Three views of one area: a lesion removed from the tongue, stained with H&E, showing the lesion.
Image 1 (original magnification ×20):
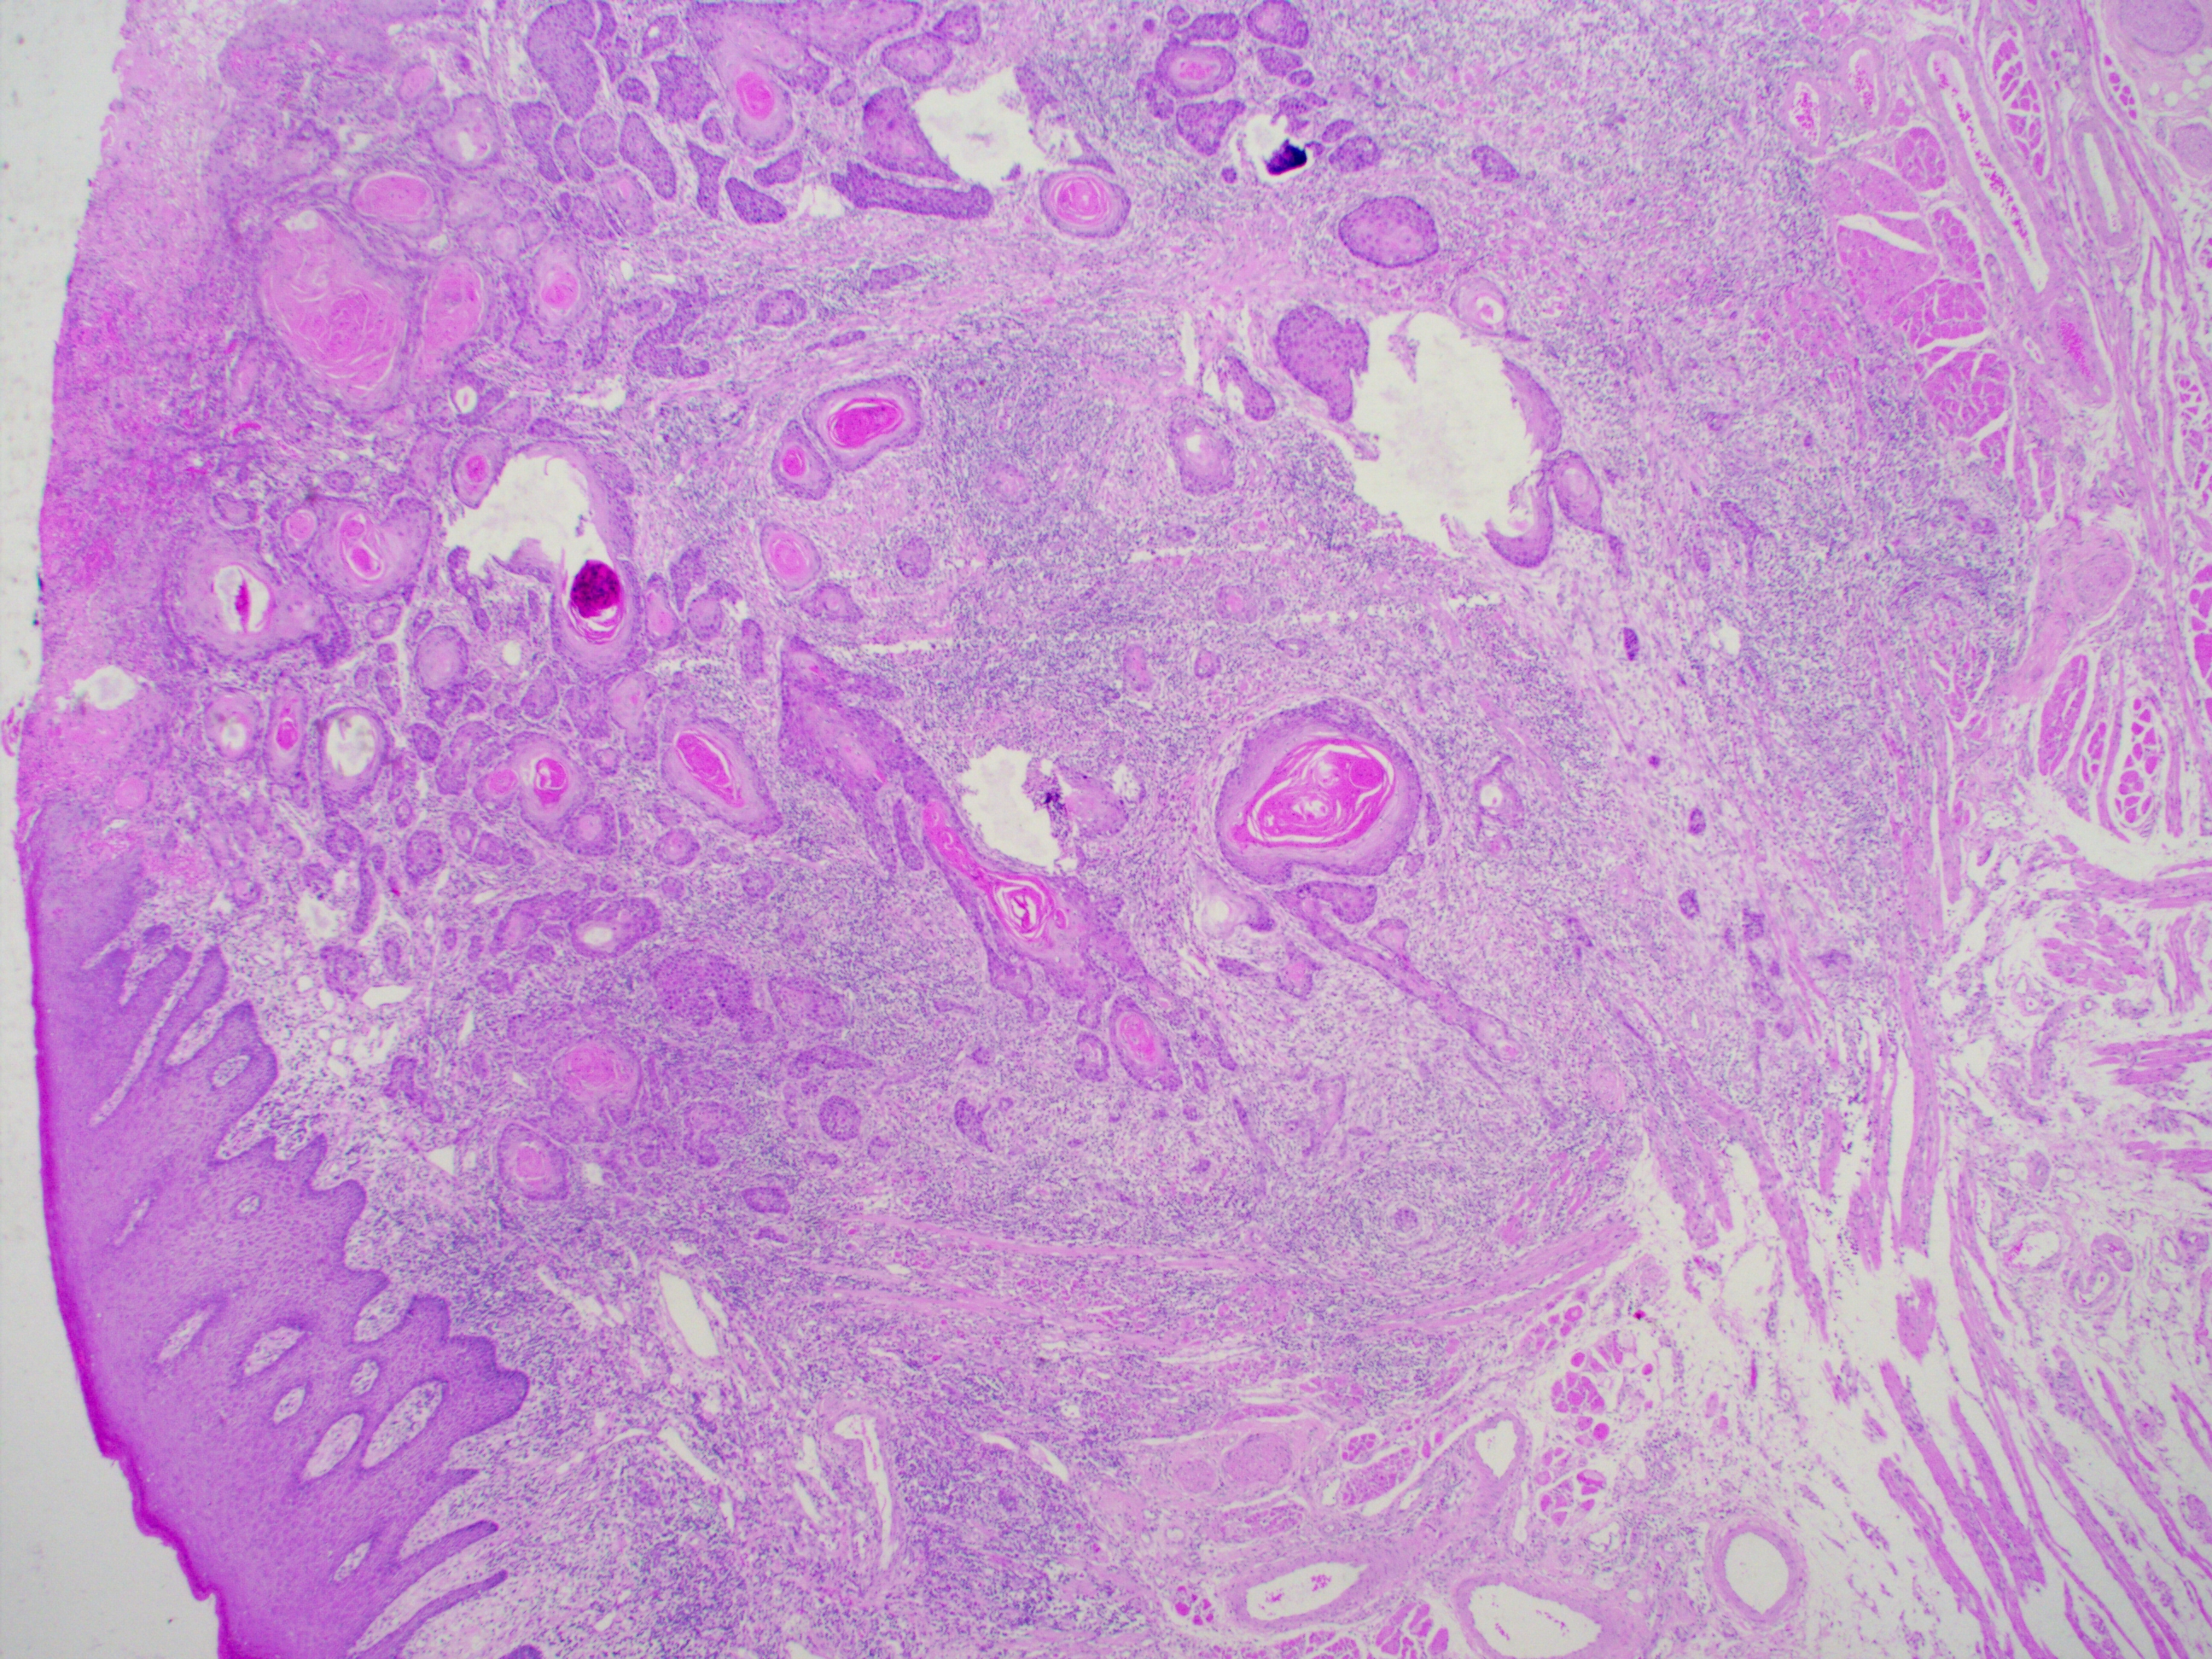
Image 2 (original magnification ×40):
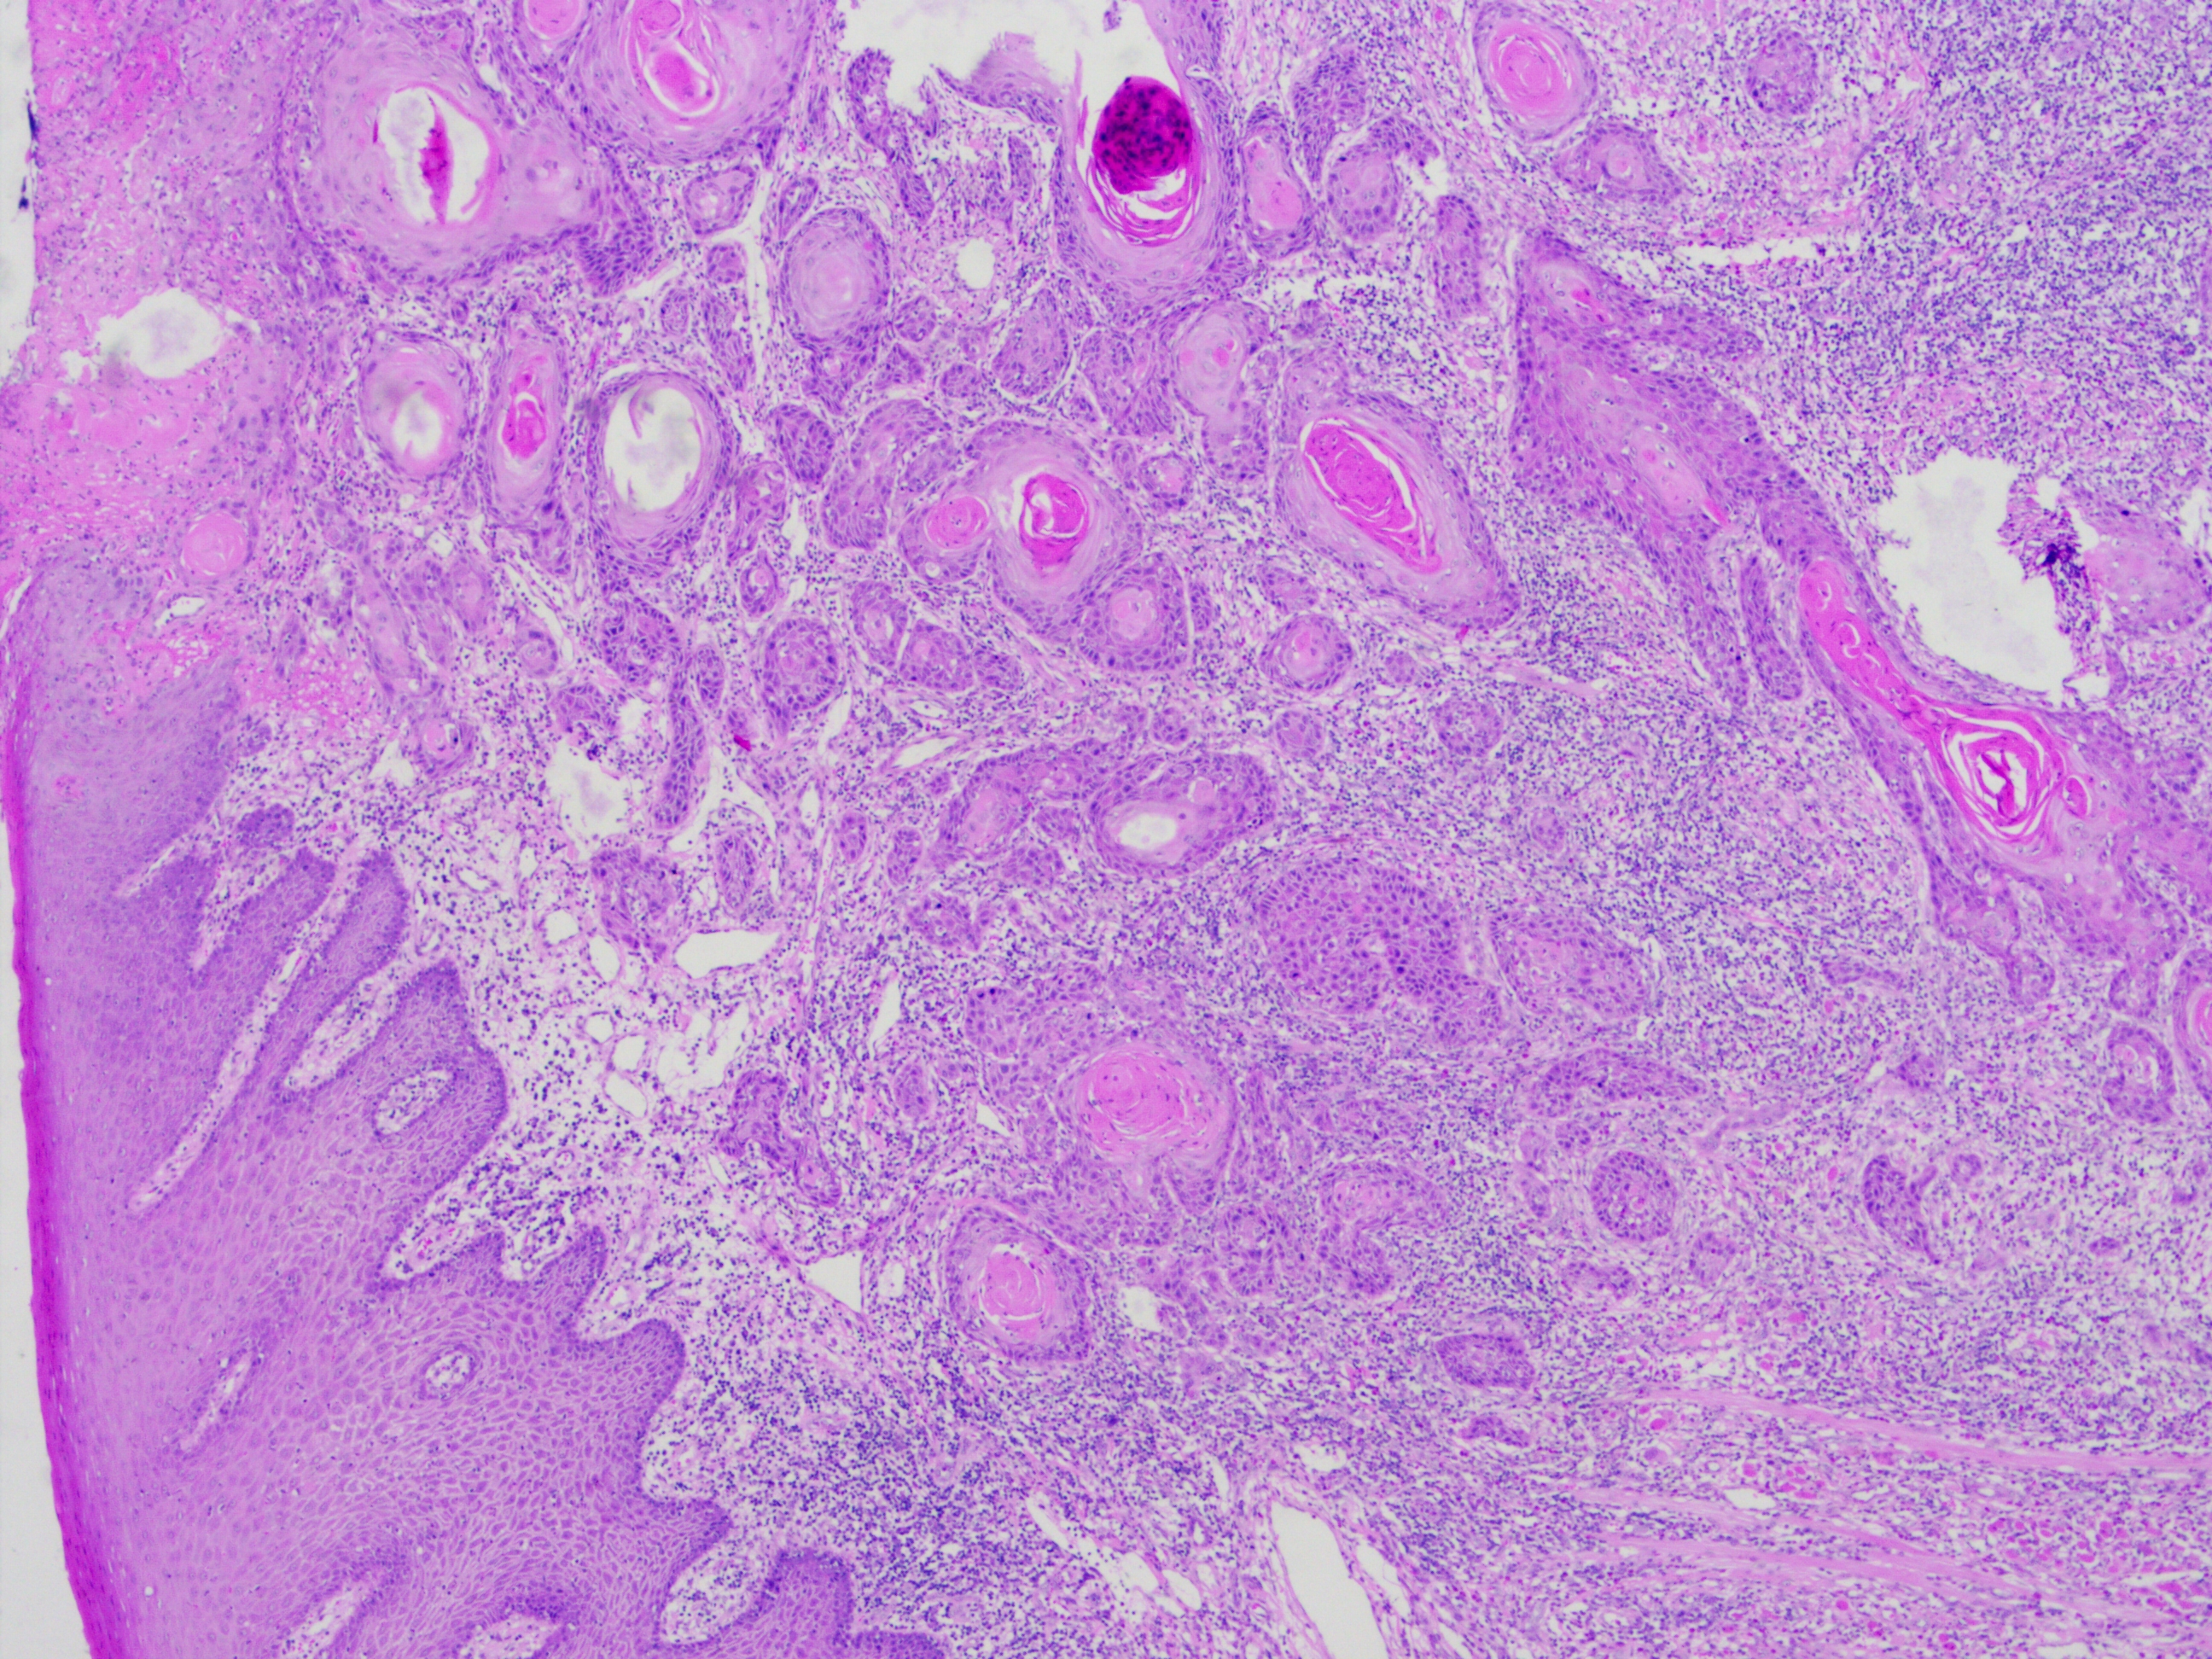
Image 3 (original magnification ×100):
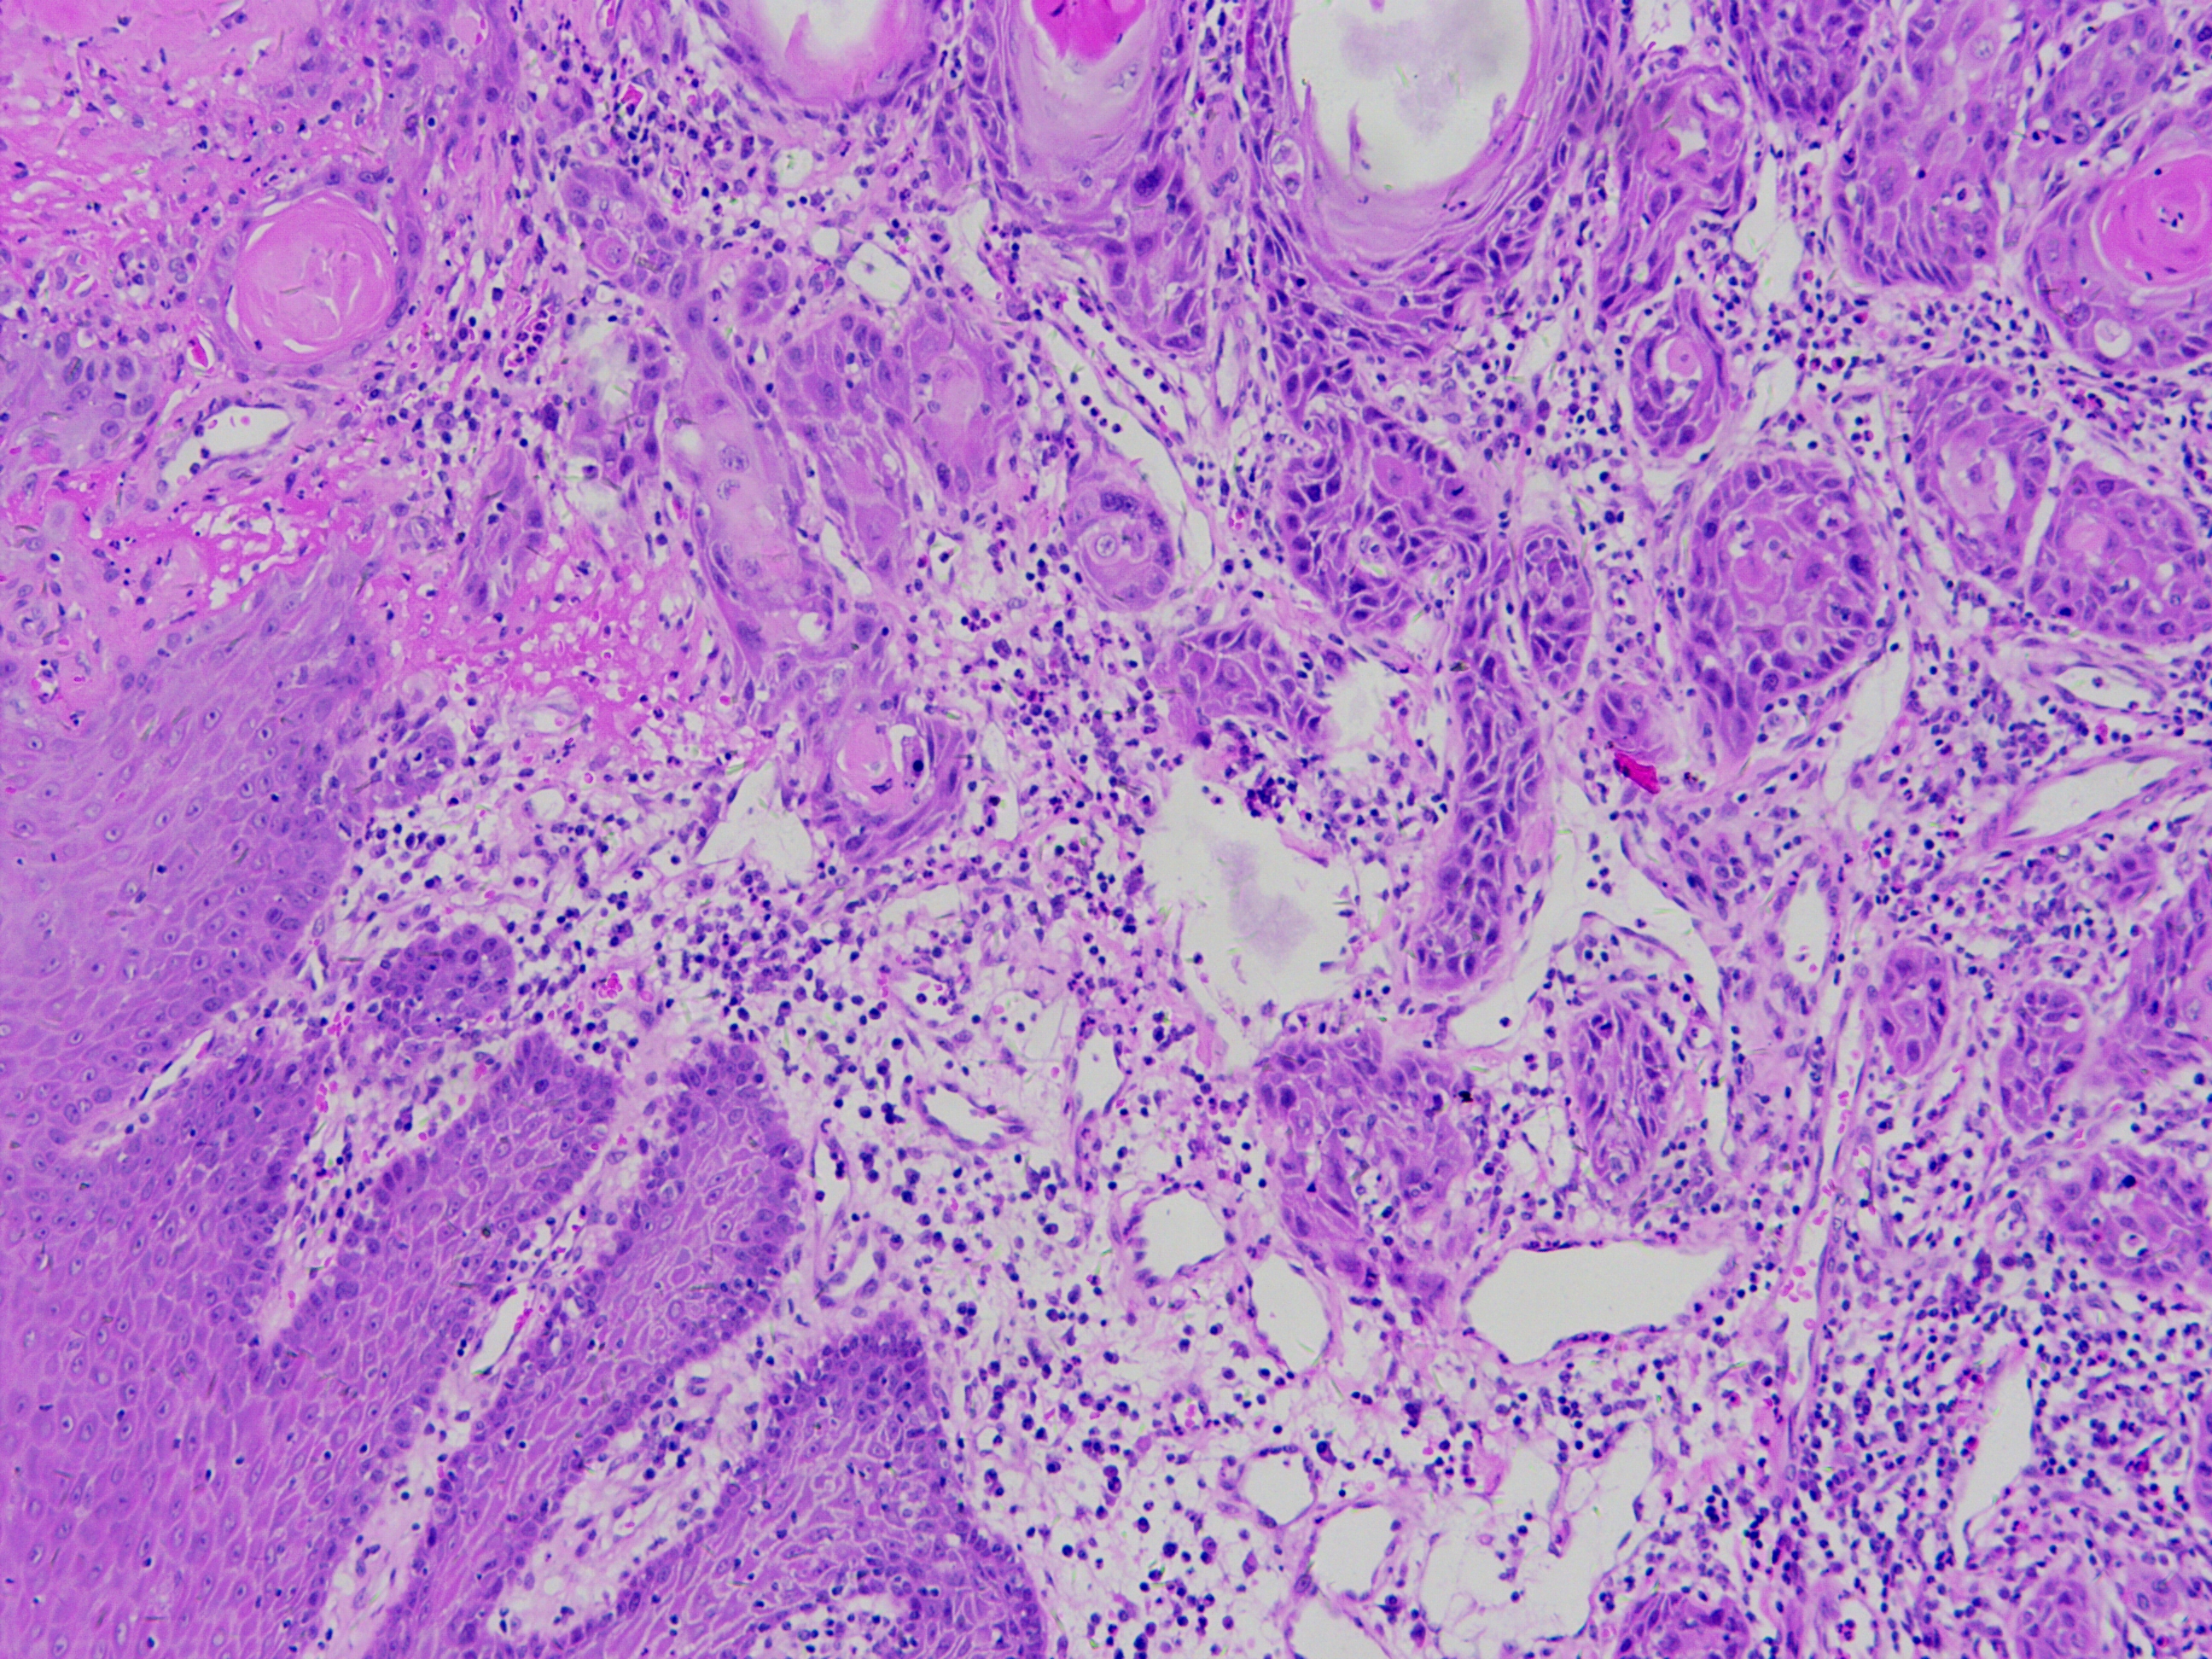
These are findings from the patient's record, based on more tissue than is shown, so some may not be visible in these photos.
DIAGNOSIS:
Oral squamous cell carcinoma, moderately differentiated.
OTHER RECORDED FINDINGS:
There is no record of perineural invasion, intravascular tumor emboli or regional lymph node metastasis. The record gives the surgical margin as clear of tumor.